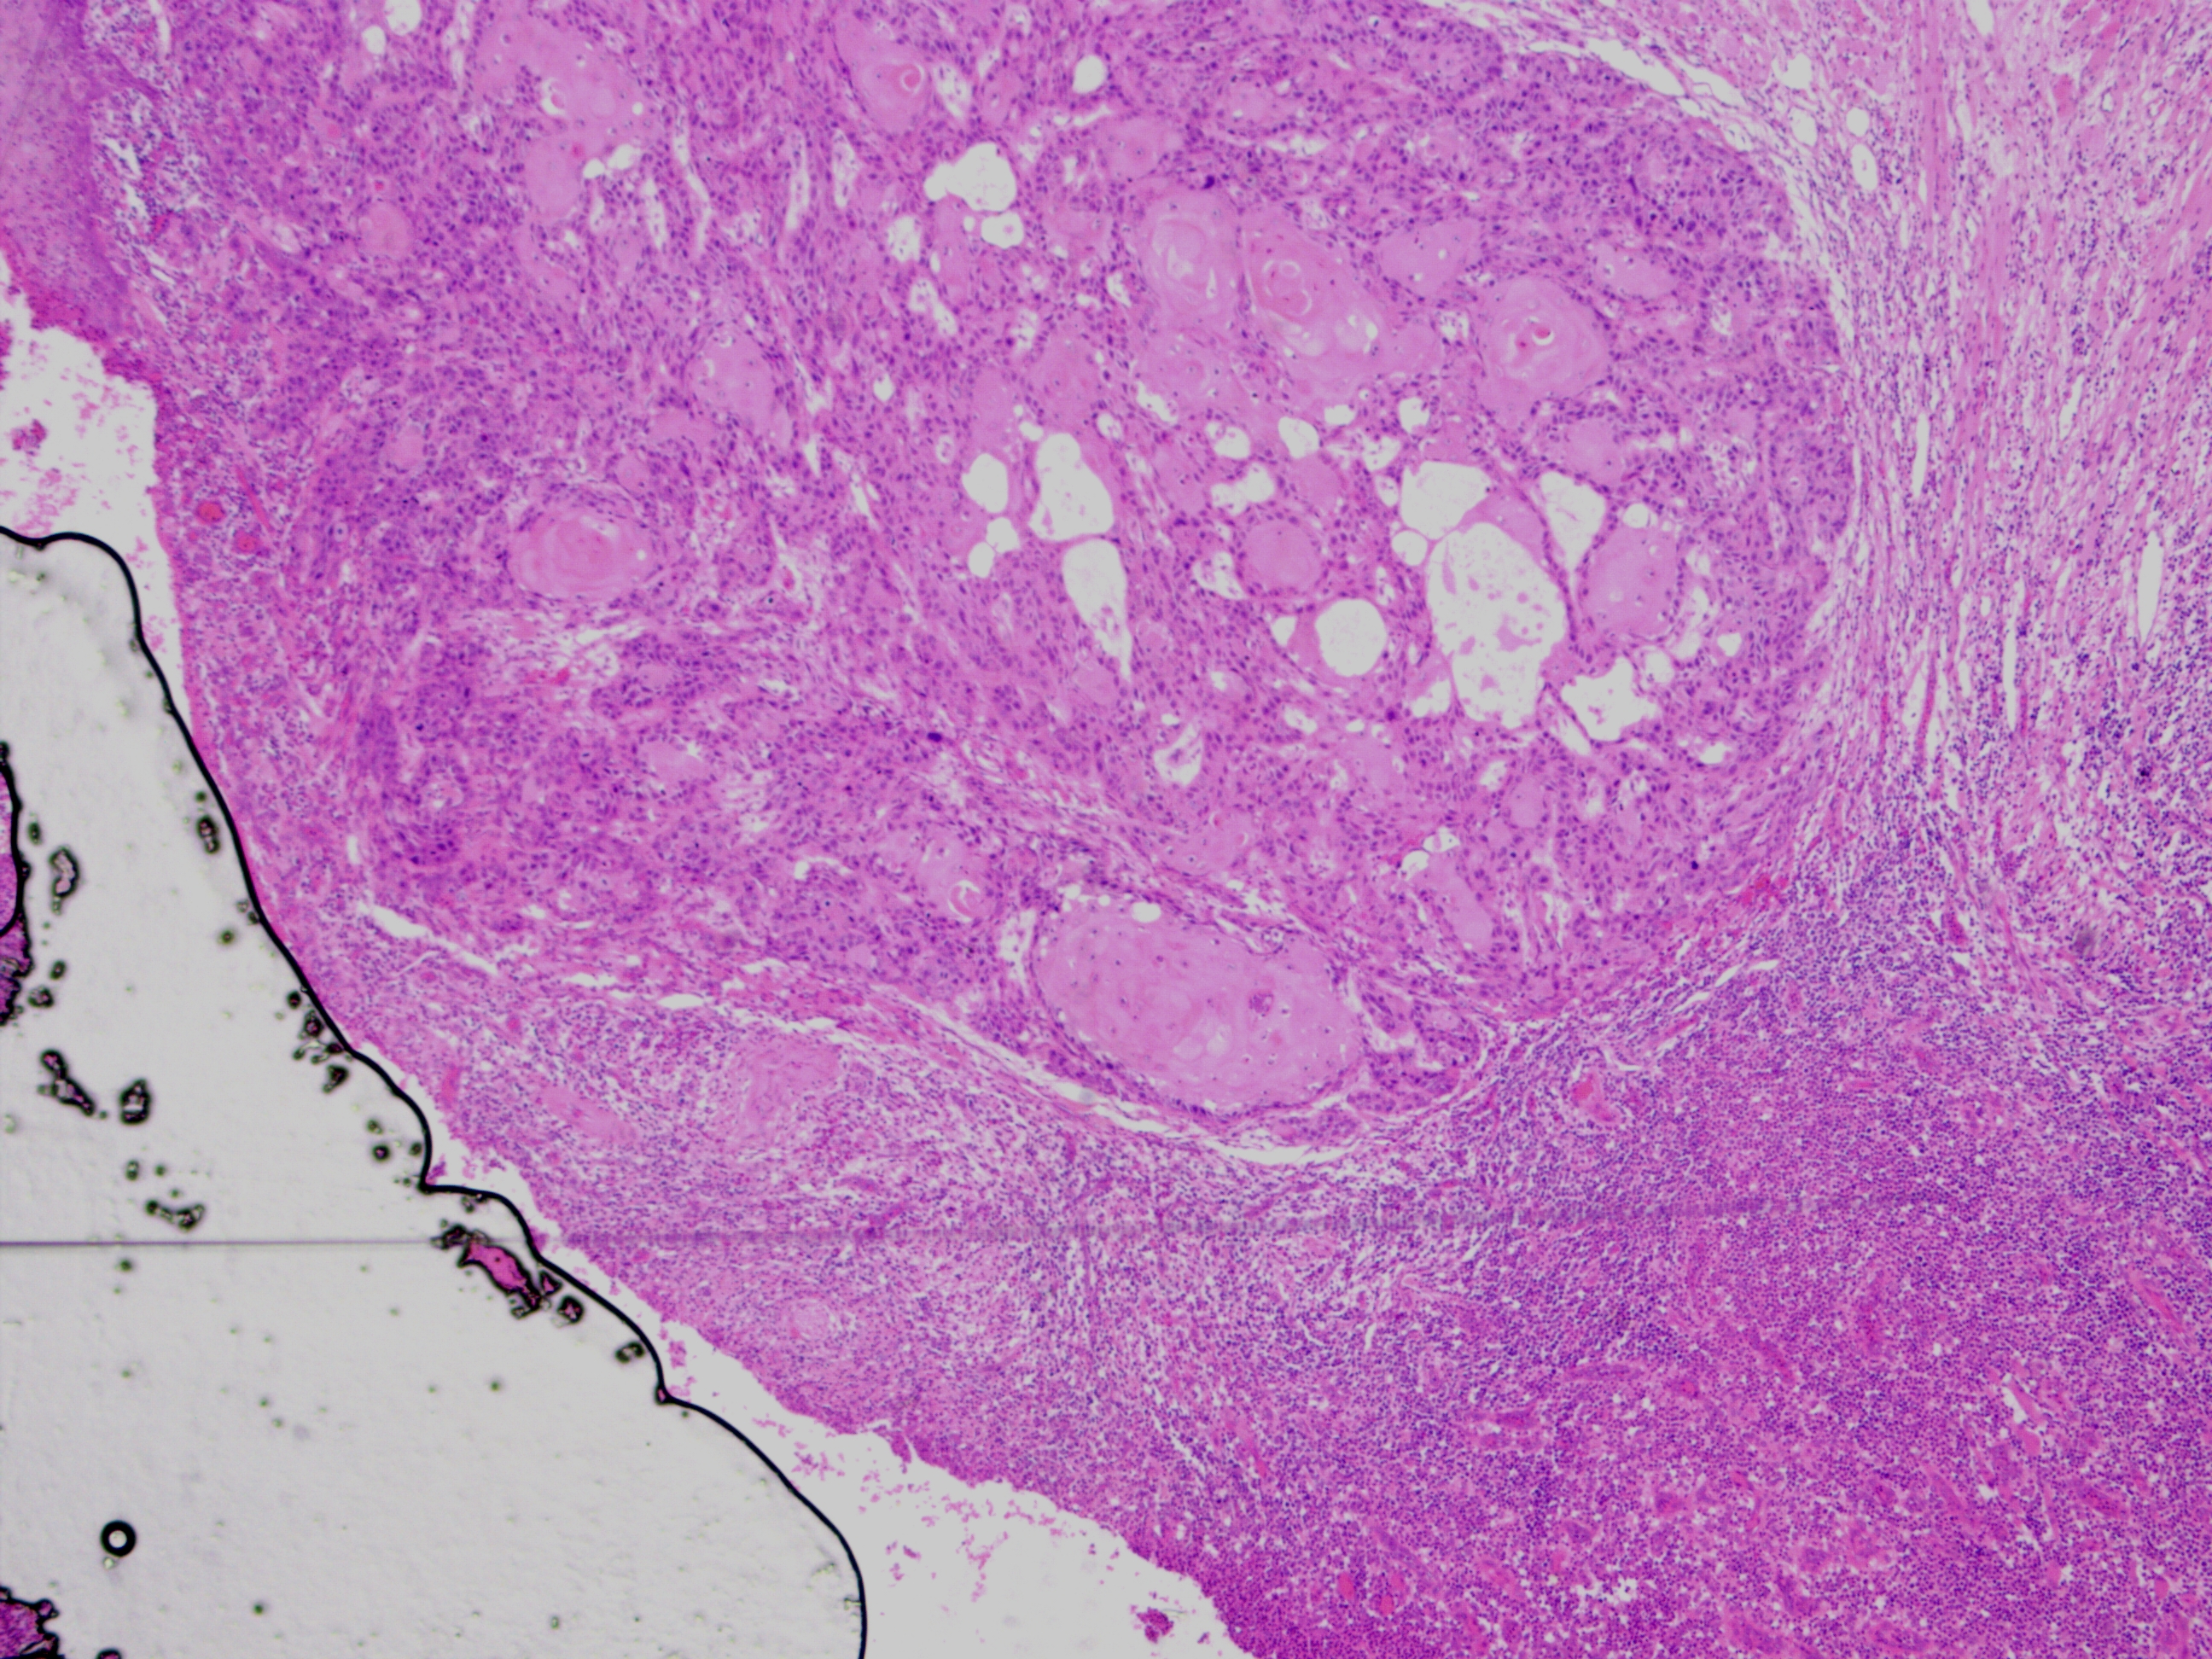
Image 1: H&E stain, 4x objective.
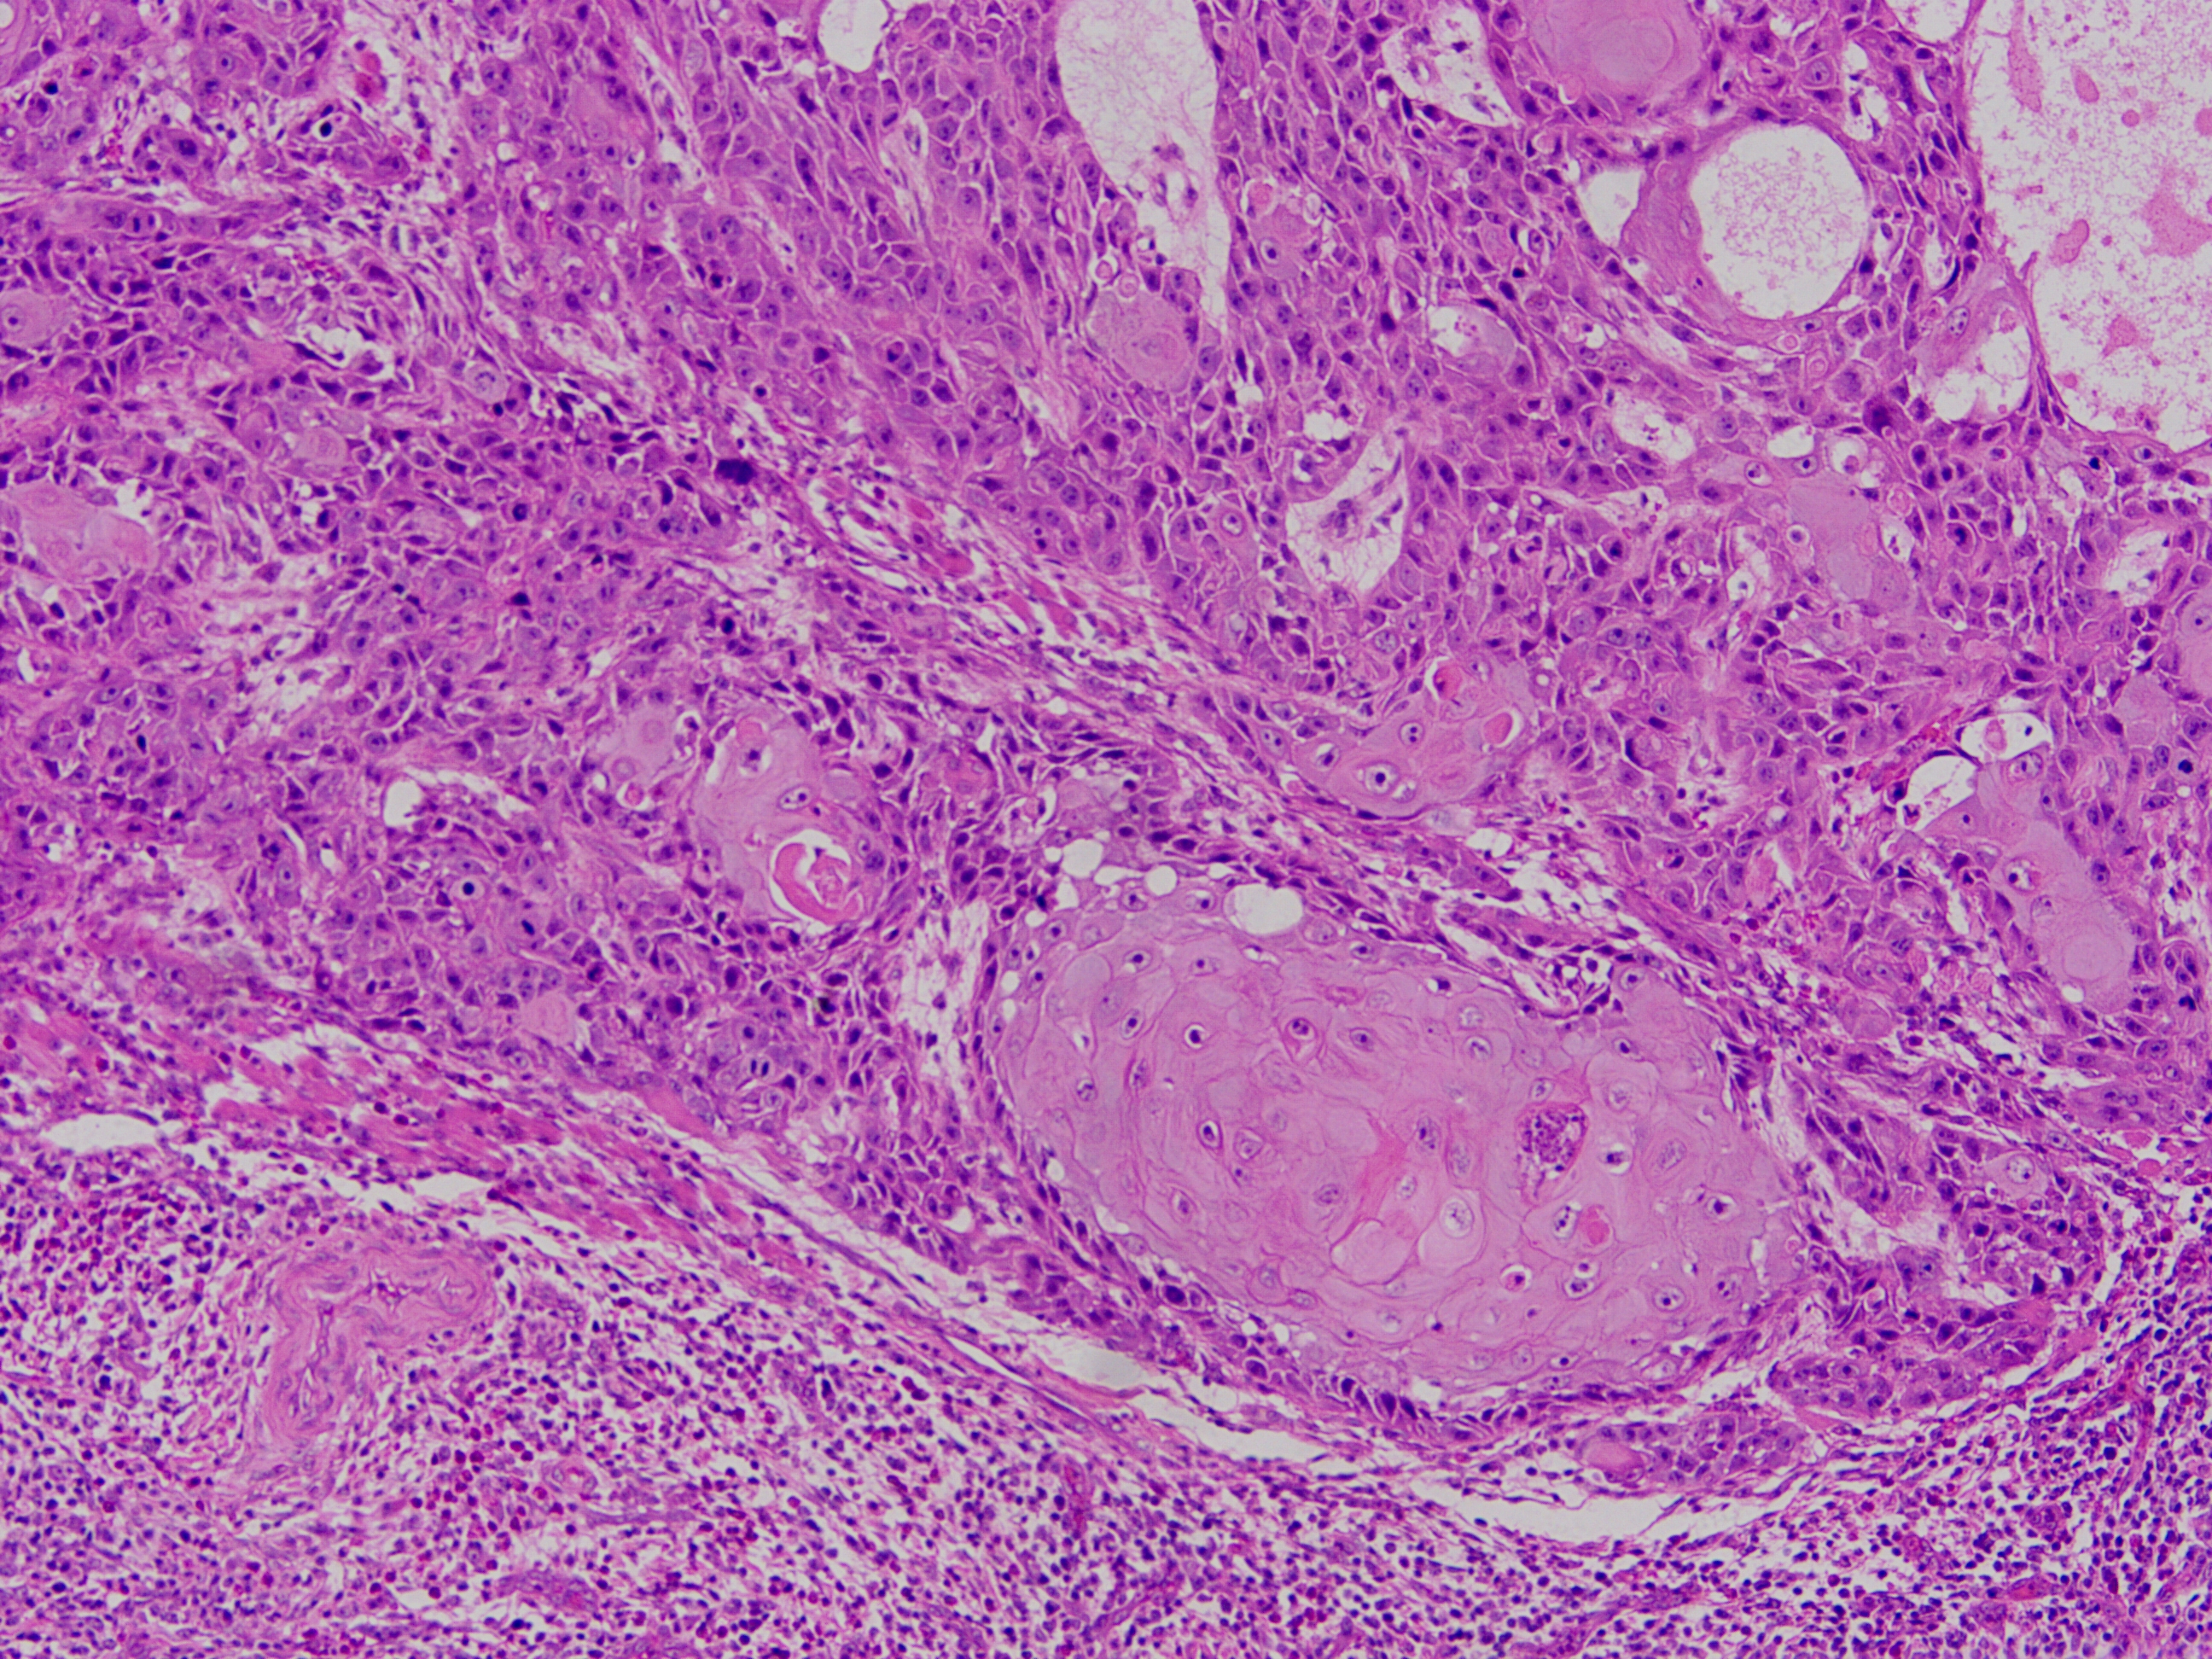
Image 2: H&E stain, 10x objective.
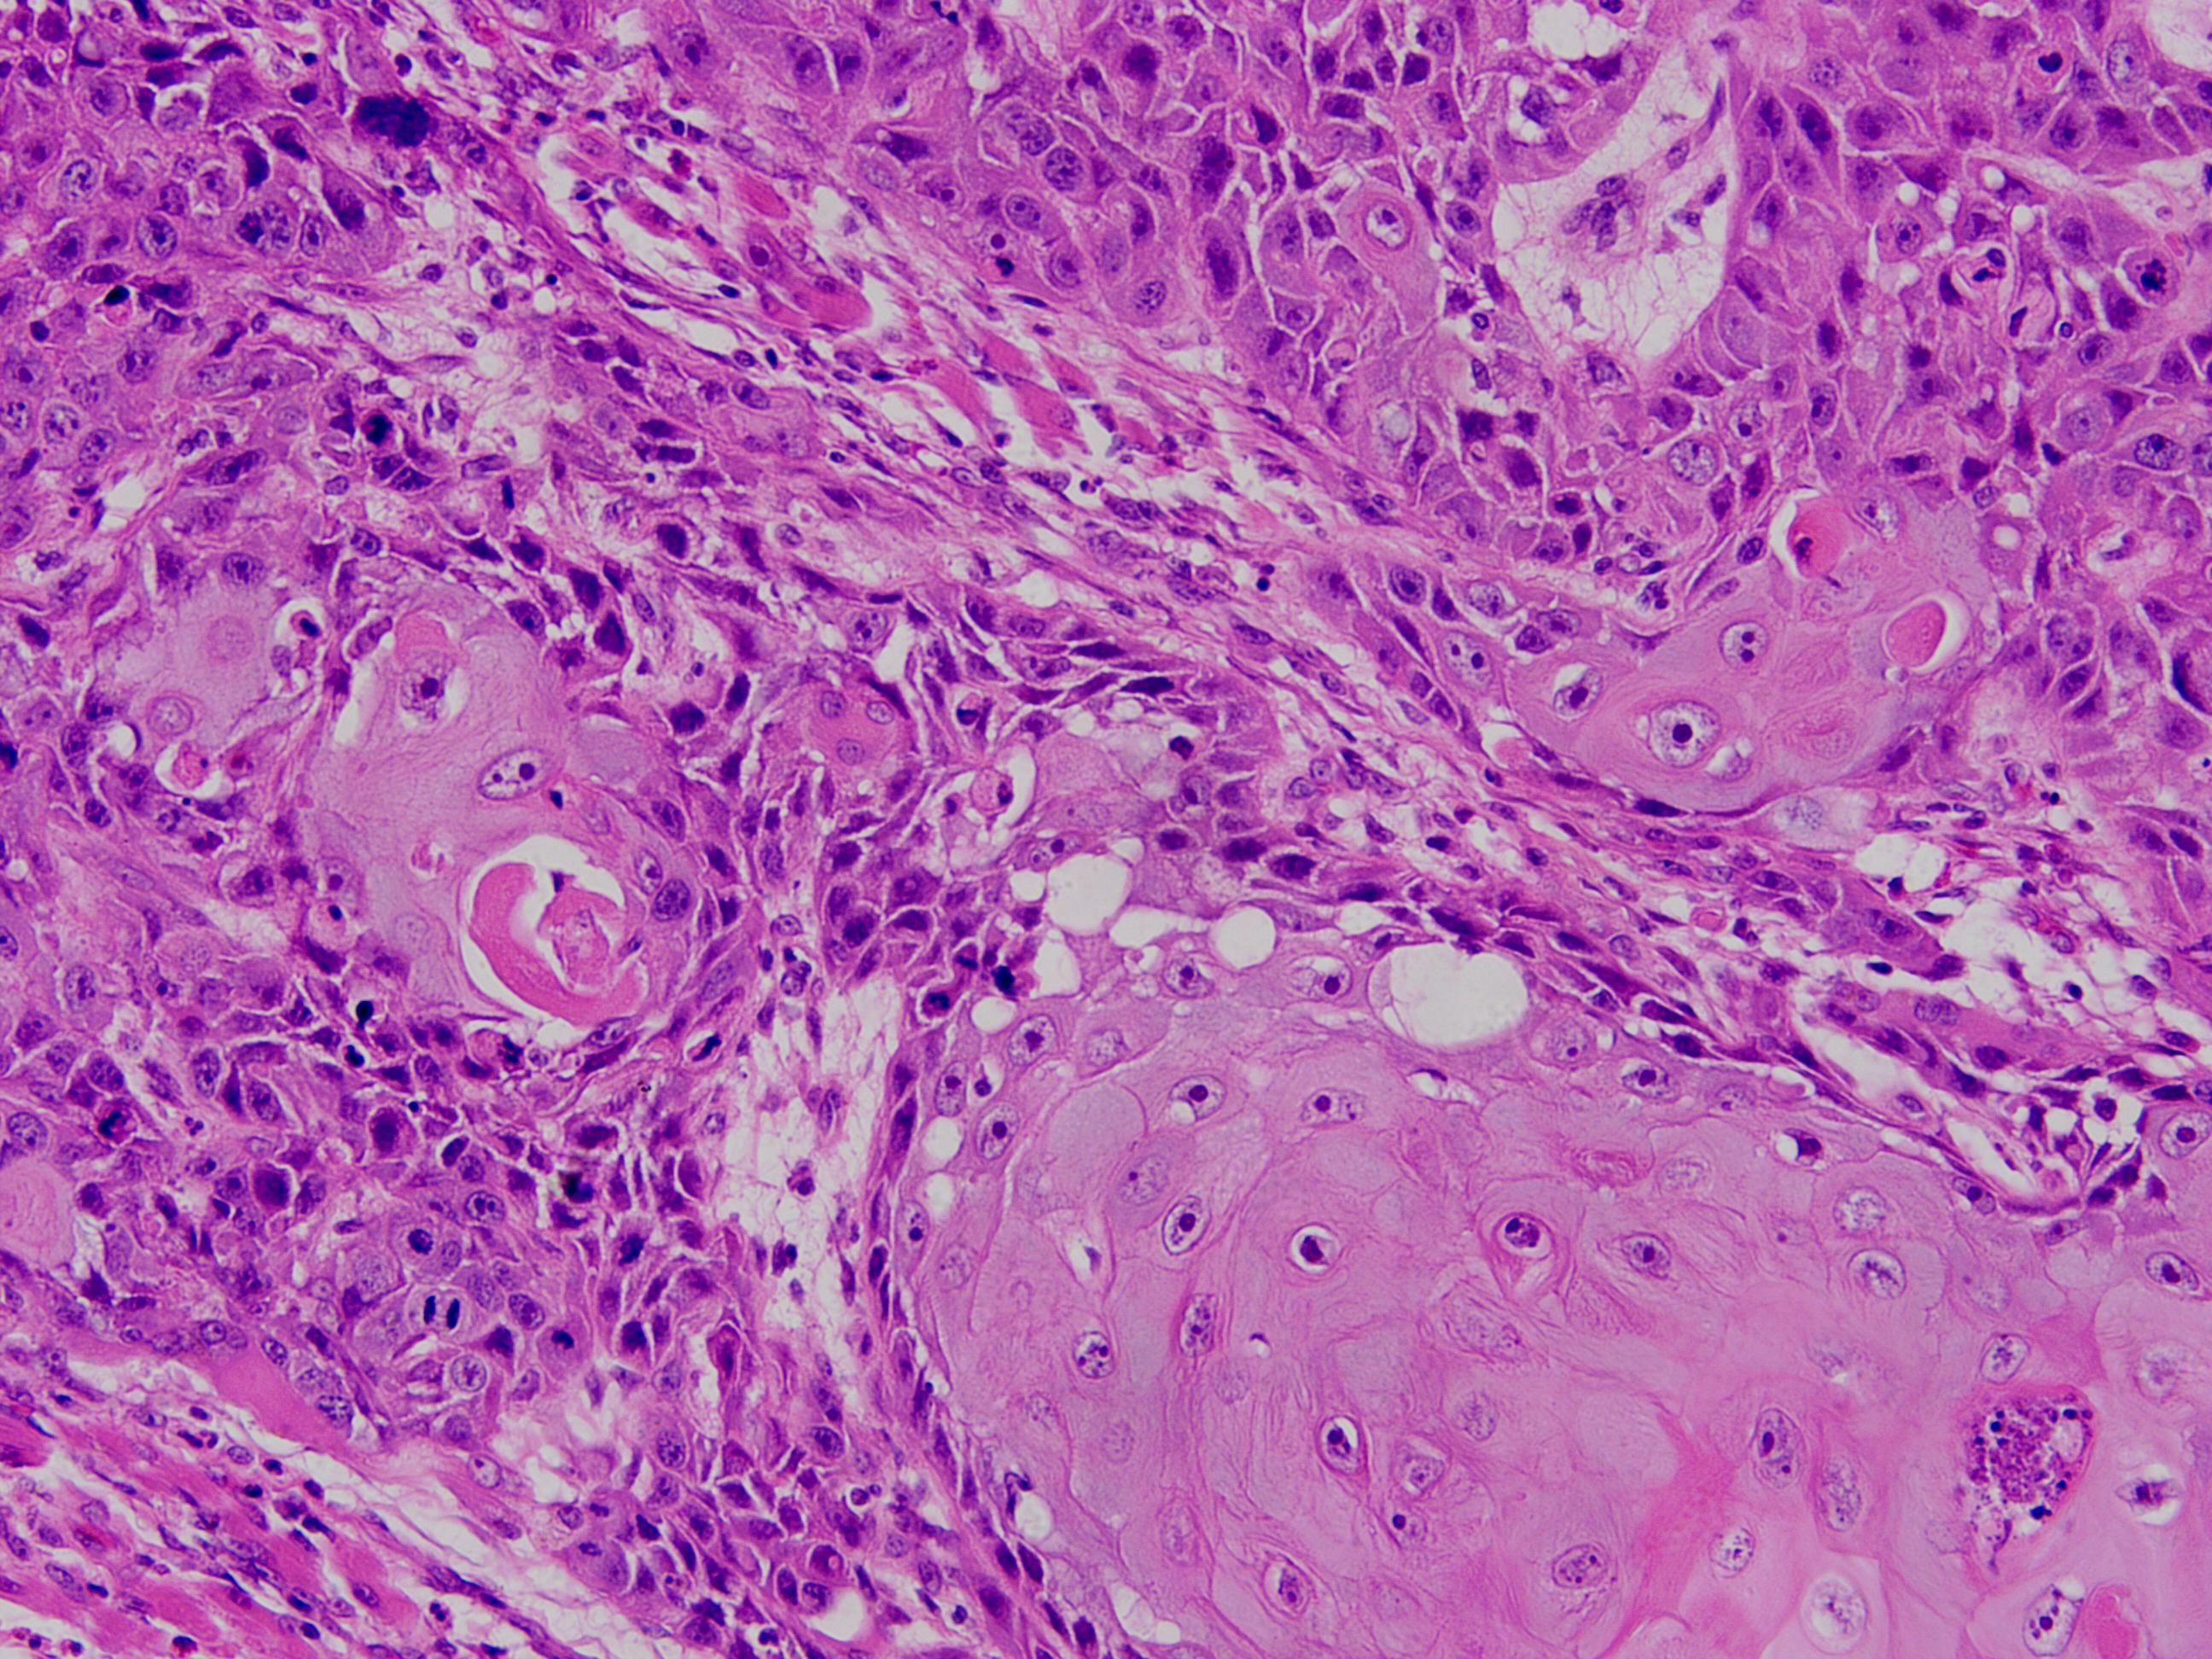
Image 3: H&E stain, 20x objective.
H&E-stained tissue from a patient who had surgery for a lesion of the tongue. The photos show the tumor core.
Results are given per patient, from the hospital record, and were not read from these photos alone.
{"diagnosis": "squamous cell carcinoma", "differentiation": "moderately differentiated", "recorded_in_chart": {"perineural_invasion": false, "vascular_invasion": false, "lymph_node_metastasis": false, "surgical_margin": "negative"}}